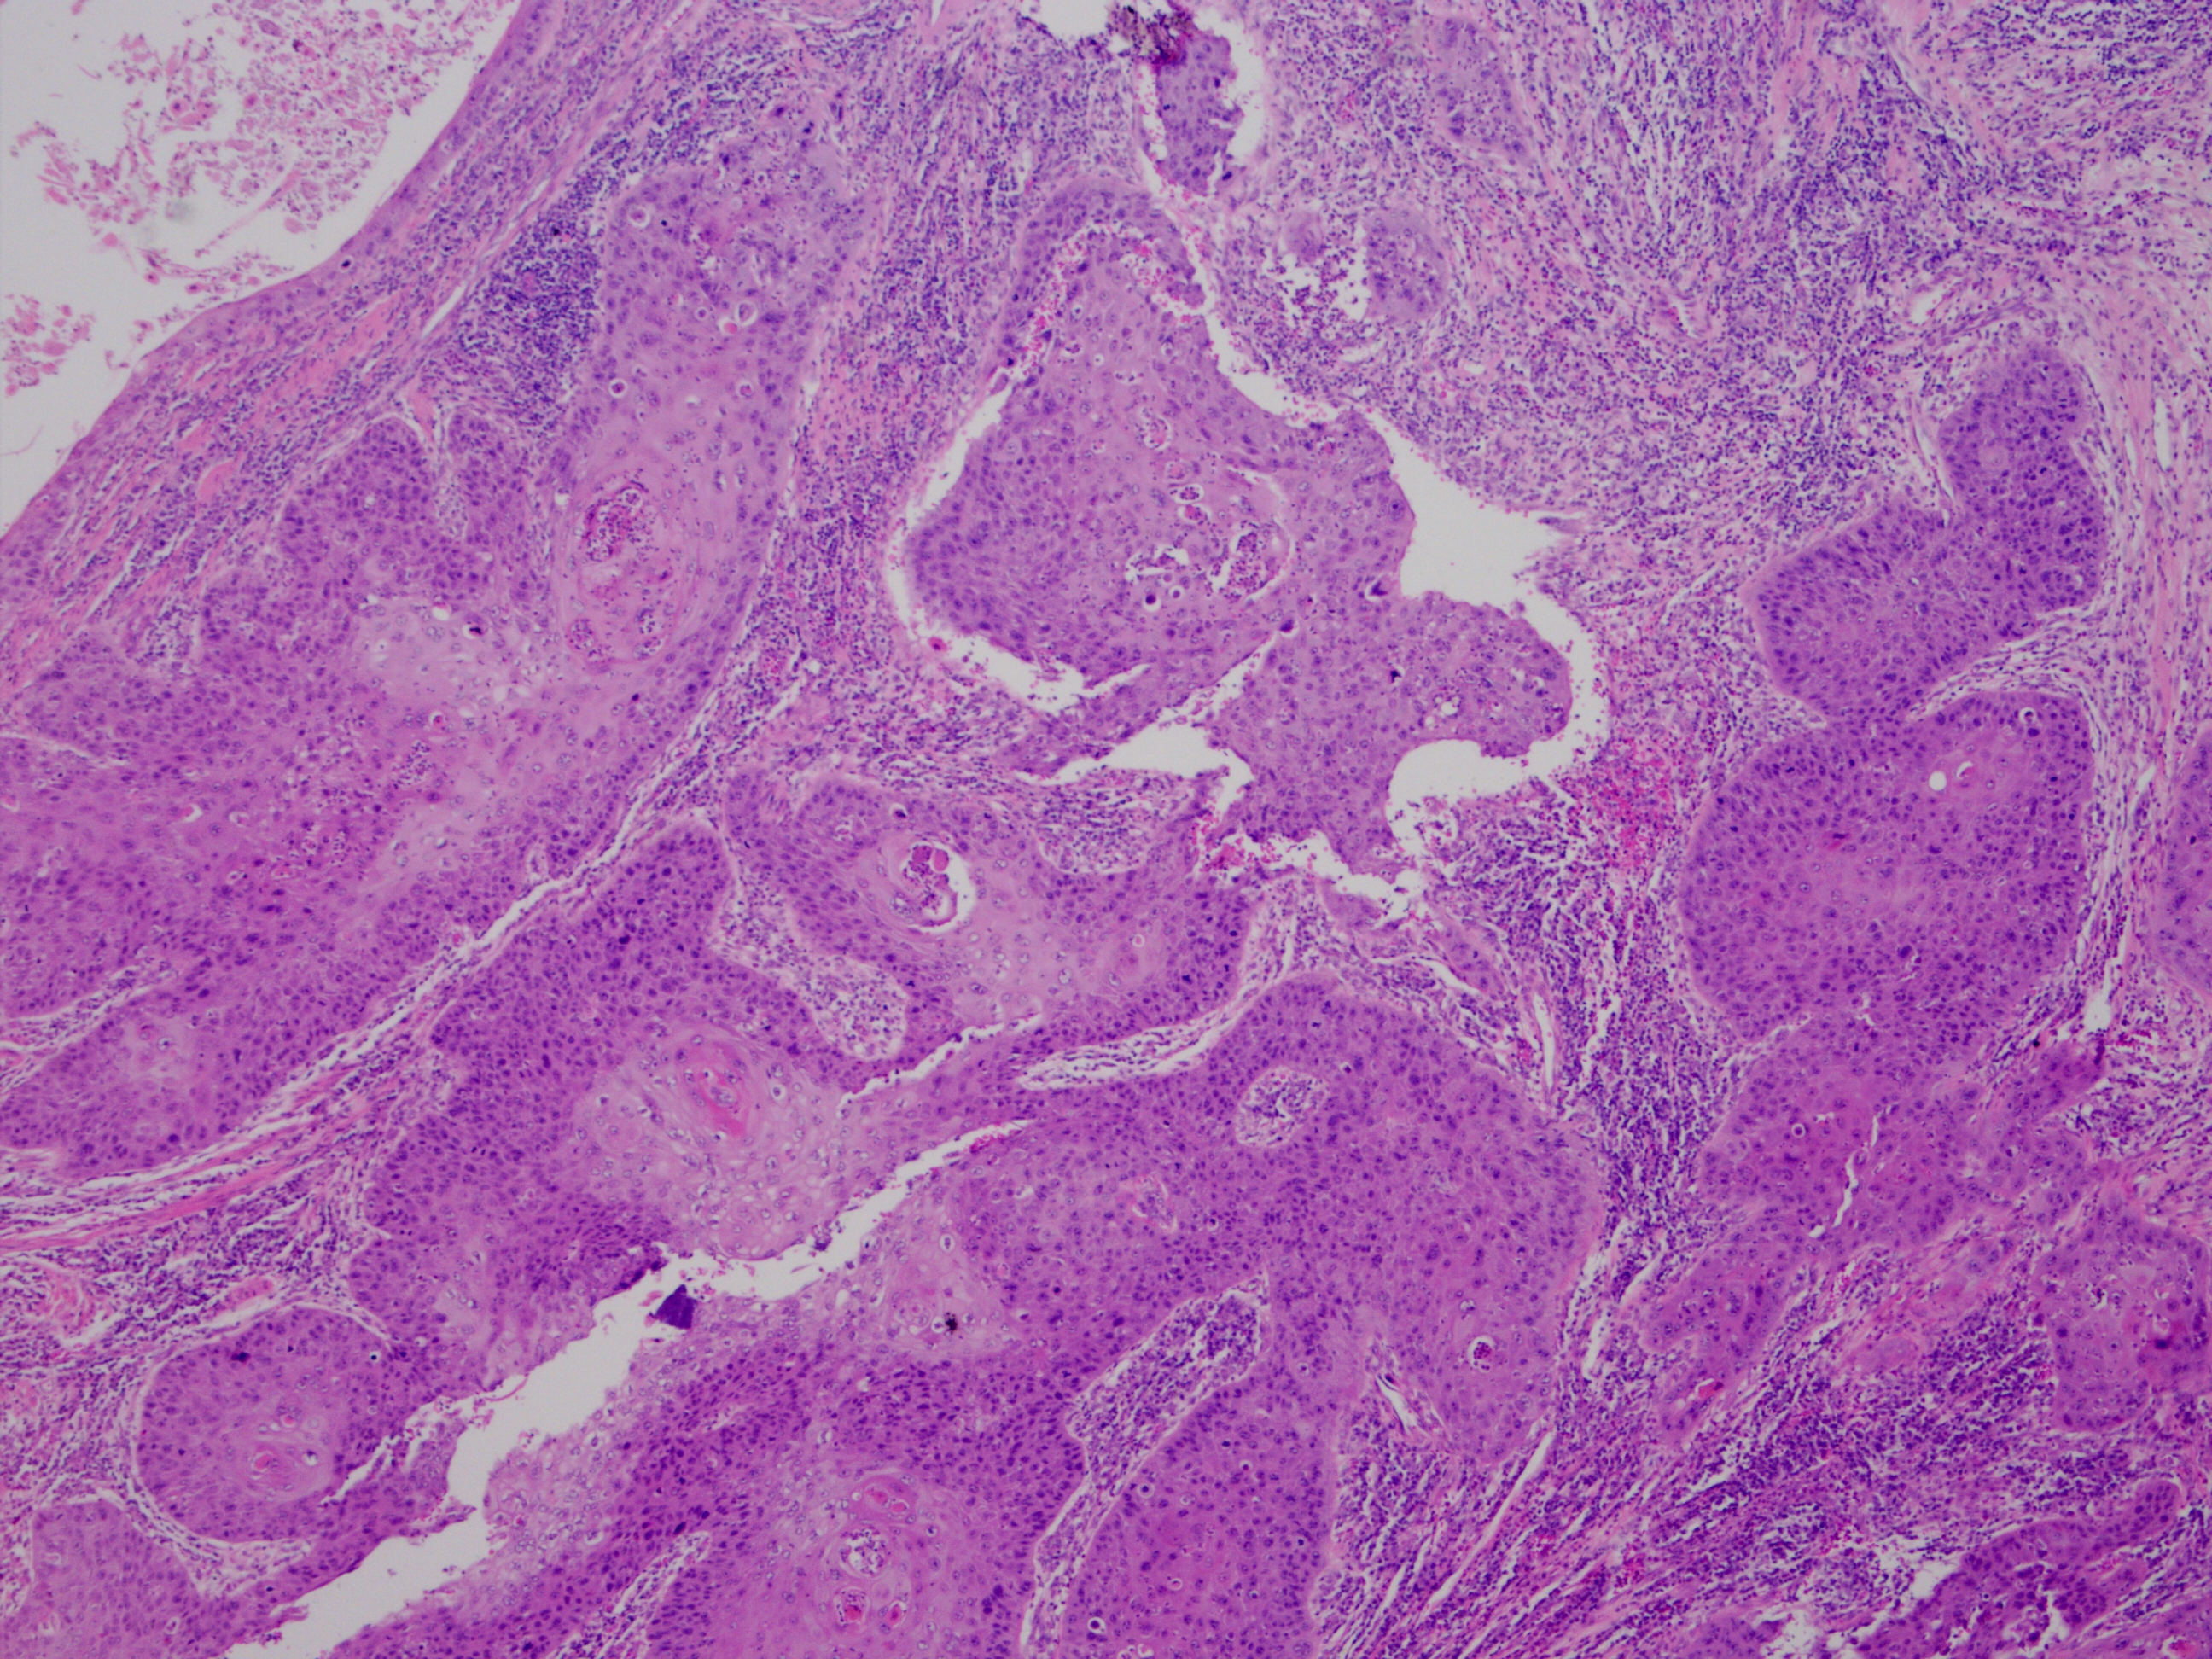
Image 1: H&E stain, original magnification x40.
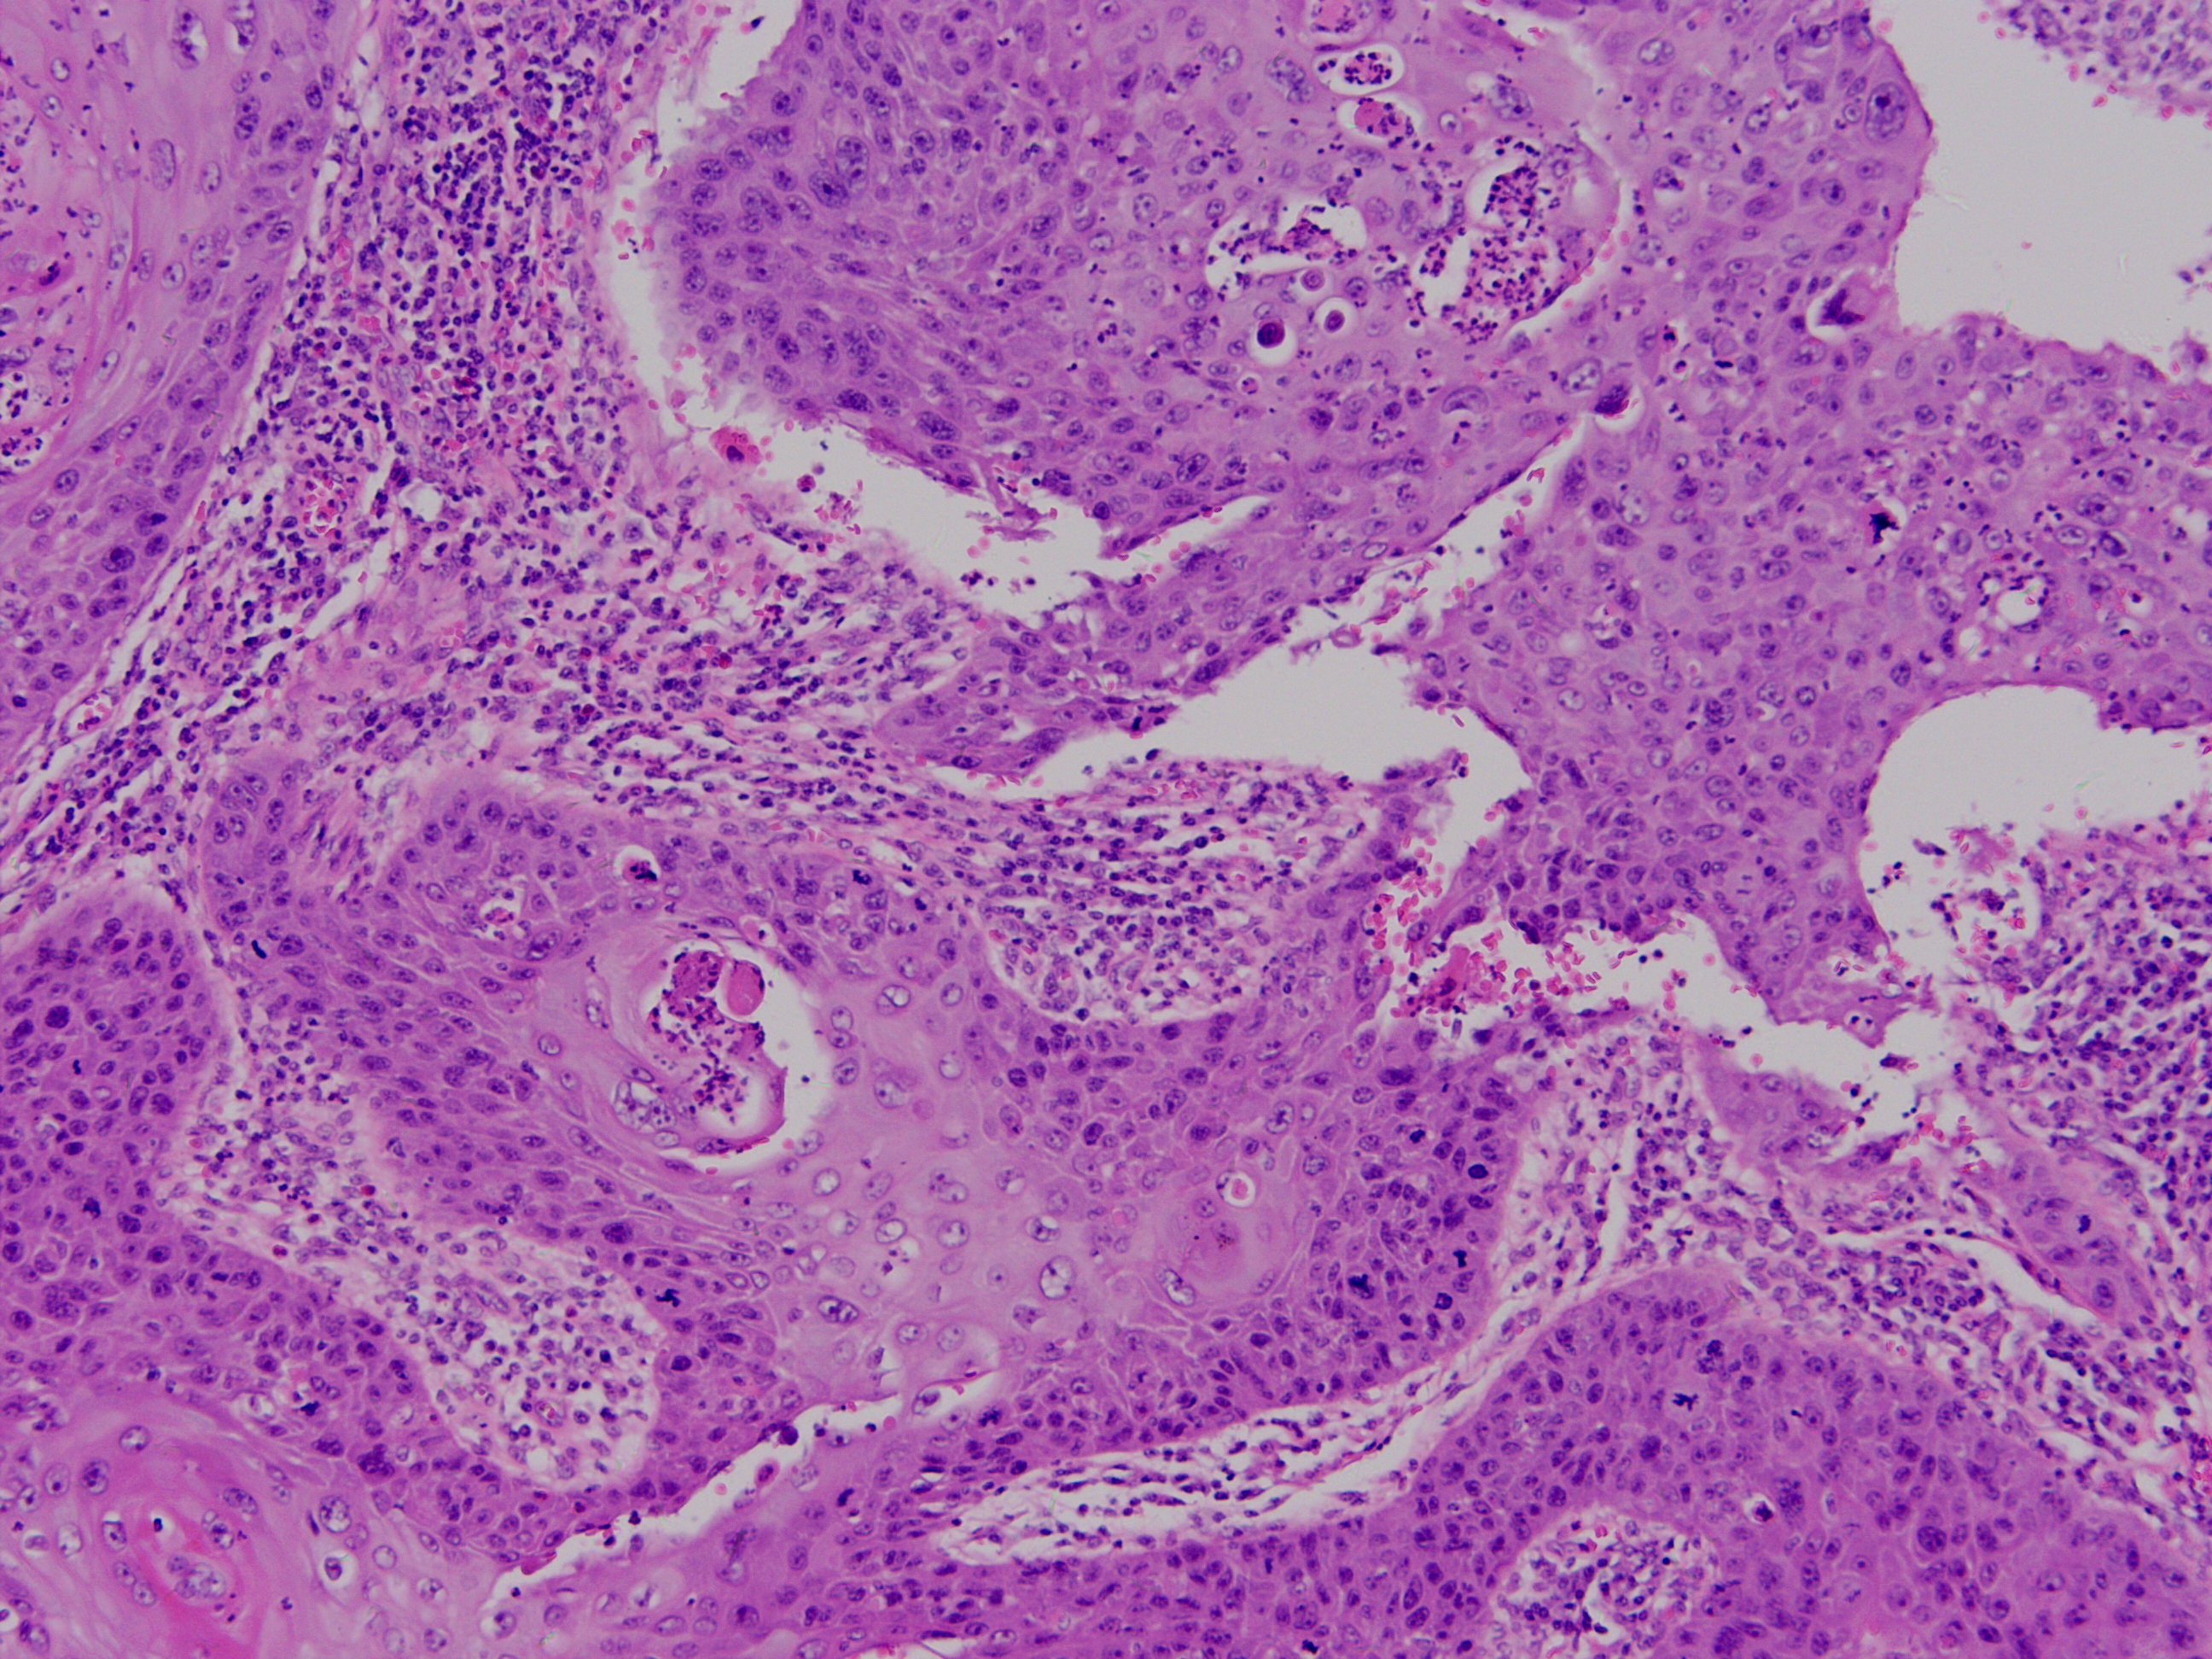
Image 2: H&E stain, original magnification x100.
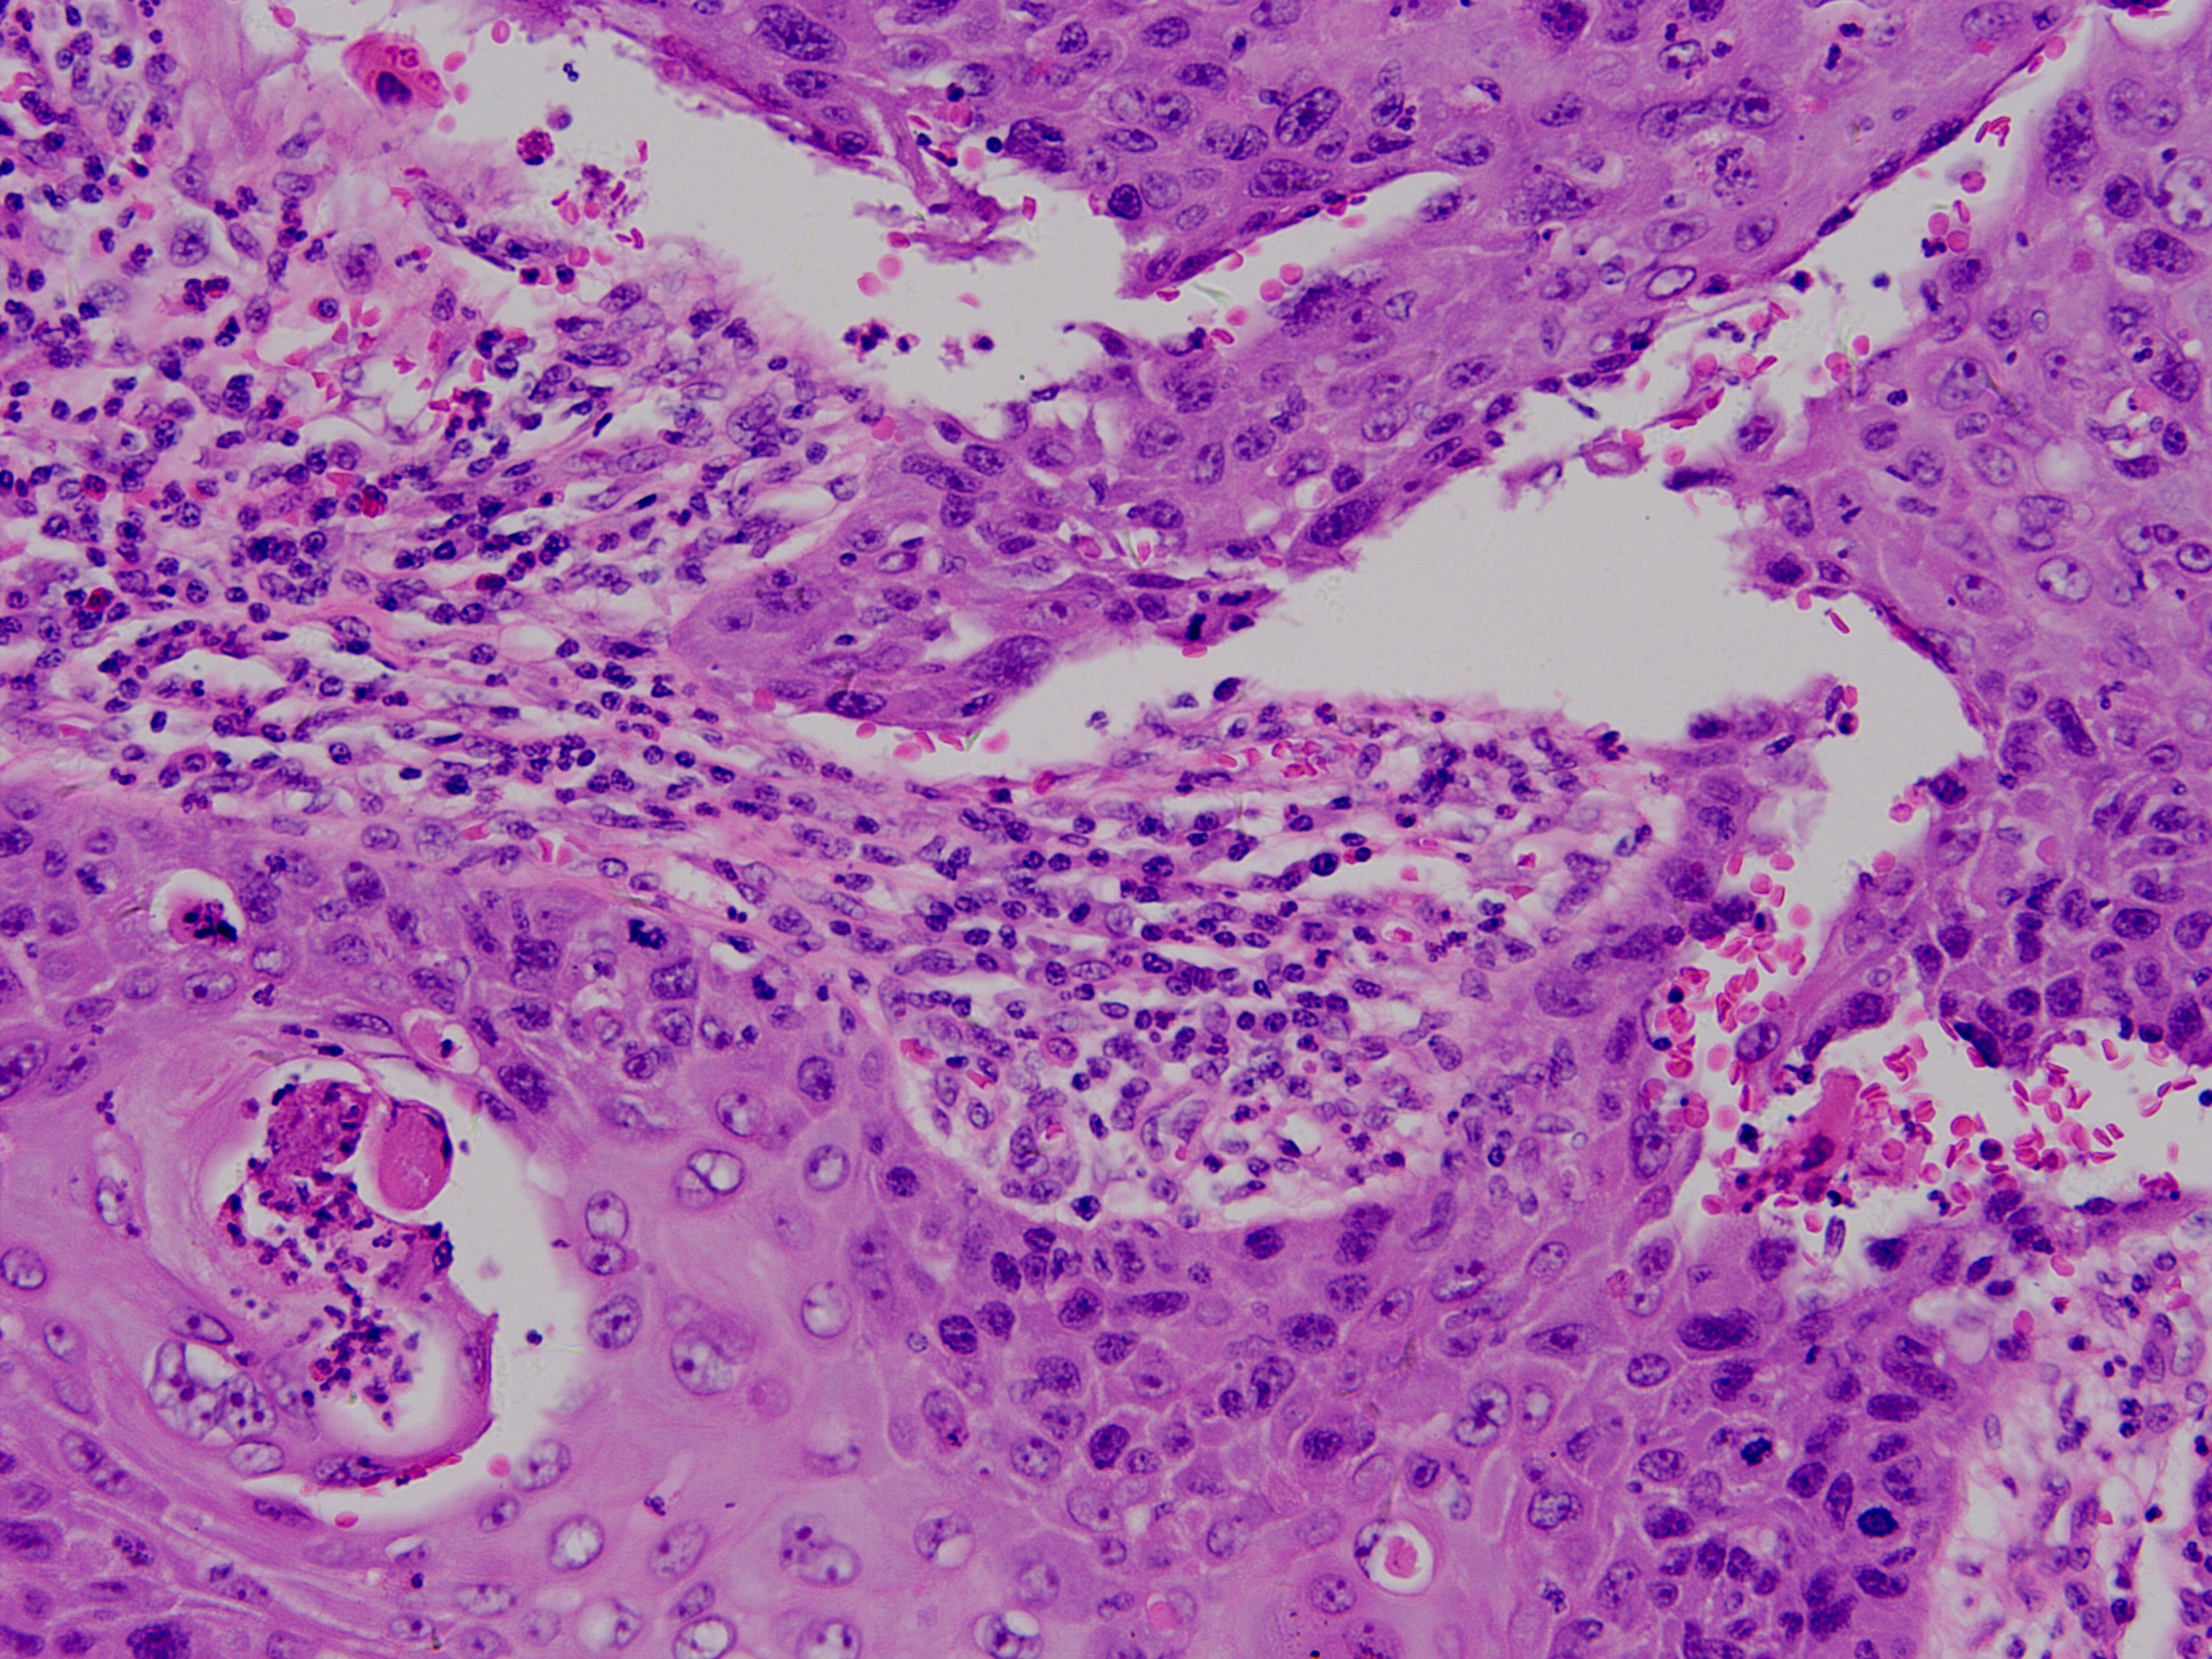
Image 3: H&E stain, original magnification x200.
Paraffin section from the gingiva or jaw, H&E: three microscope photos from the tumor core.
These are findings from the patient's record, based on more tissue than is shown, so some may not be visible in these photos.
Diagnosis: squamous cell carcinoma
Histologic grade: well differentiated
Perineural invasion: none recorded
Intravascular tumor emboli: none recorded
Lymph node metastasis: none recorded
Surgical margin: clear of tumor